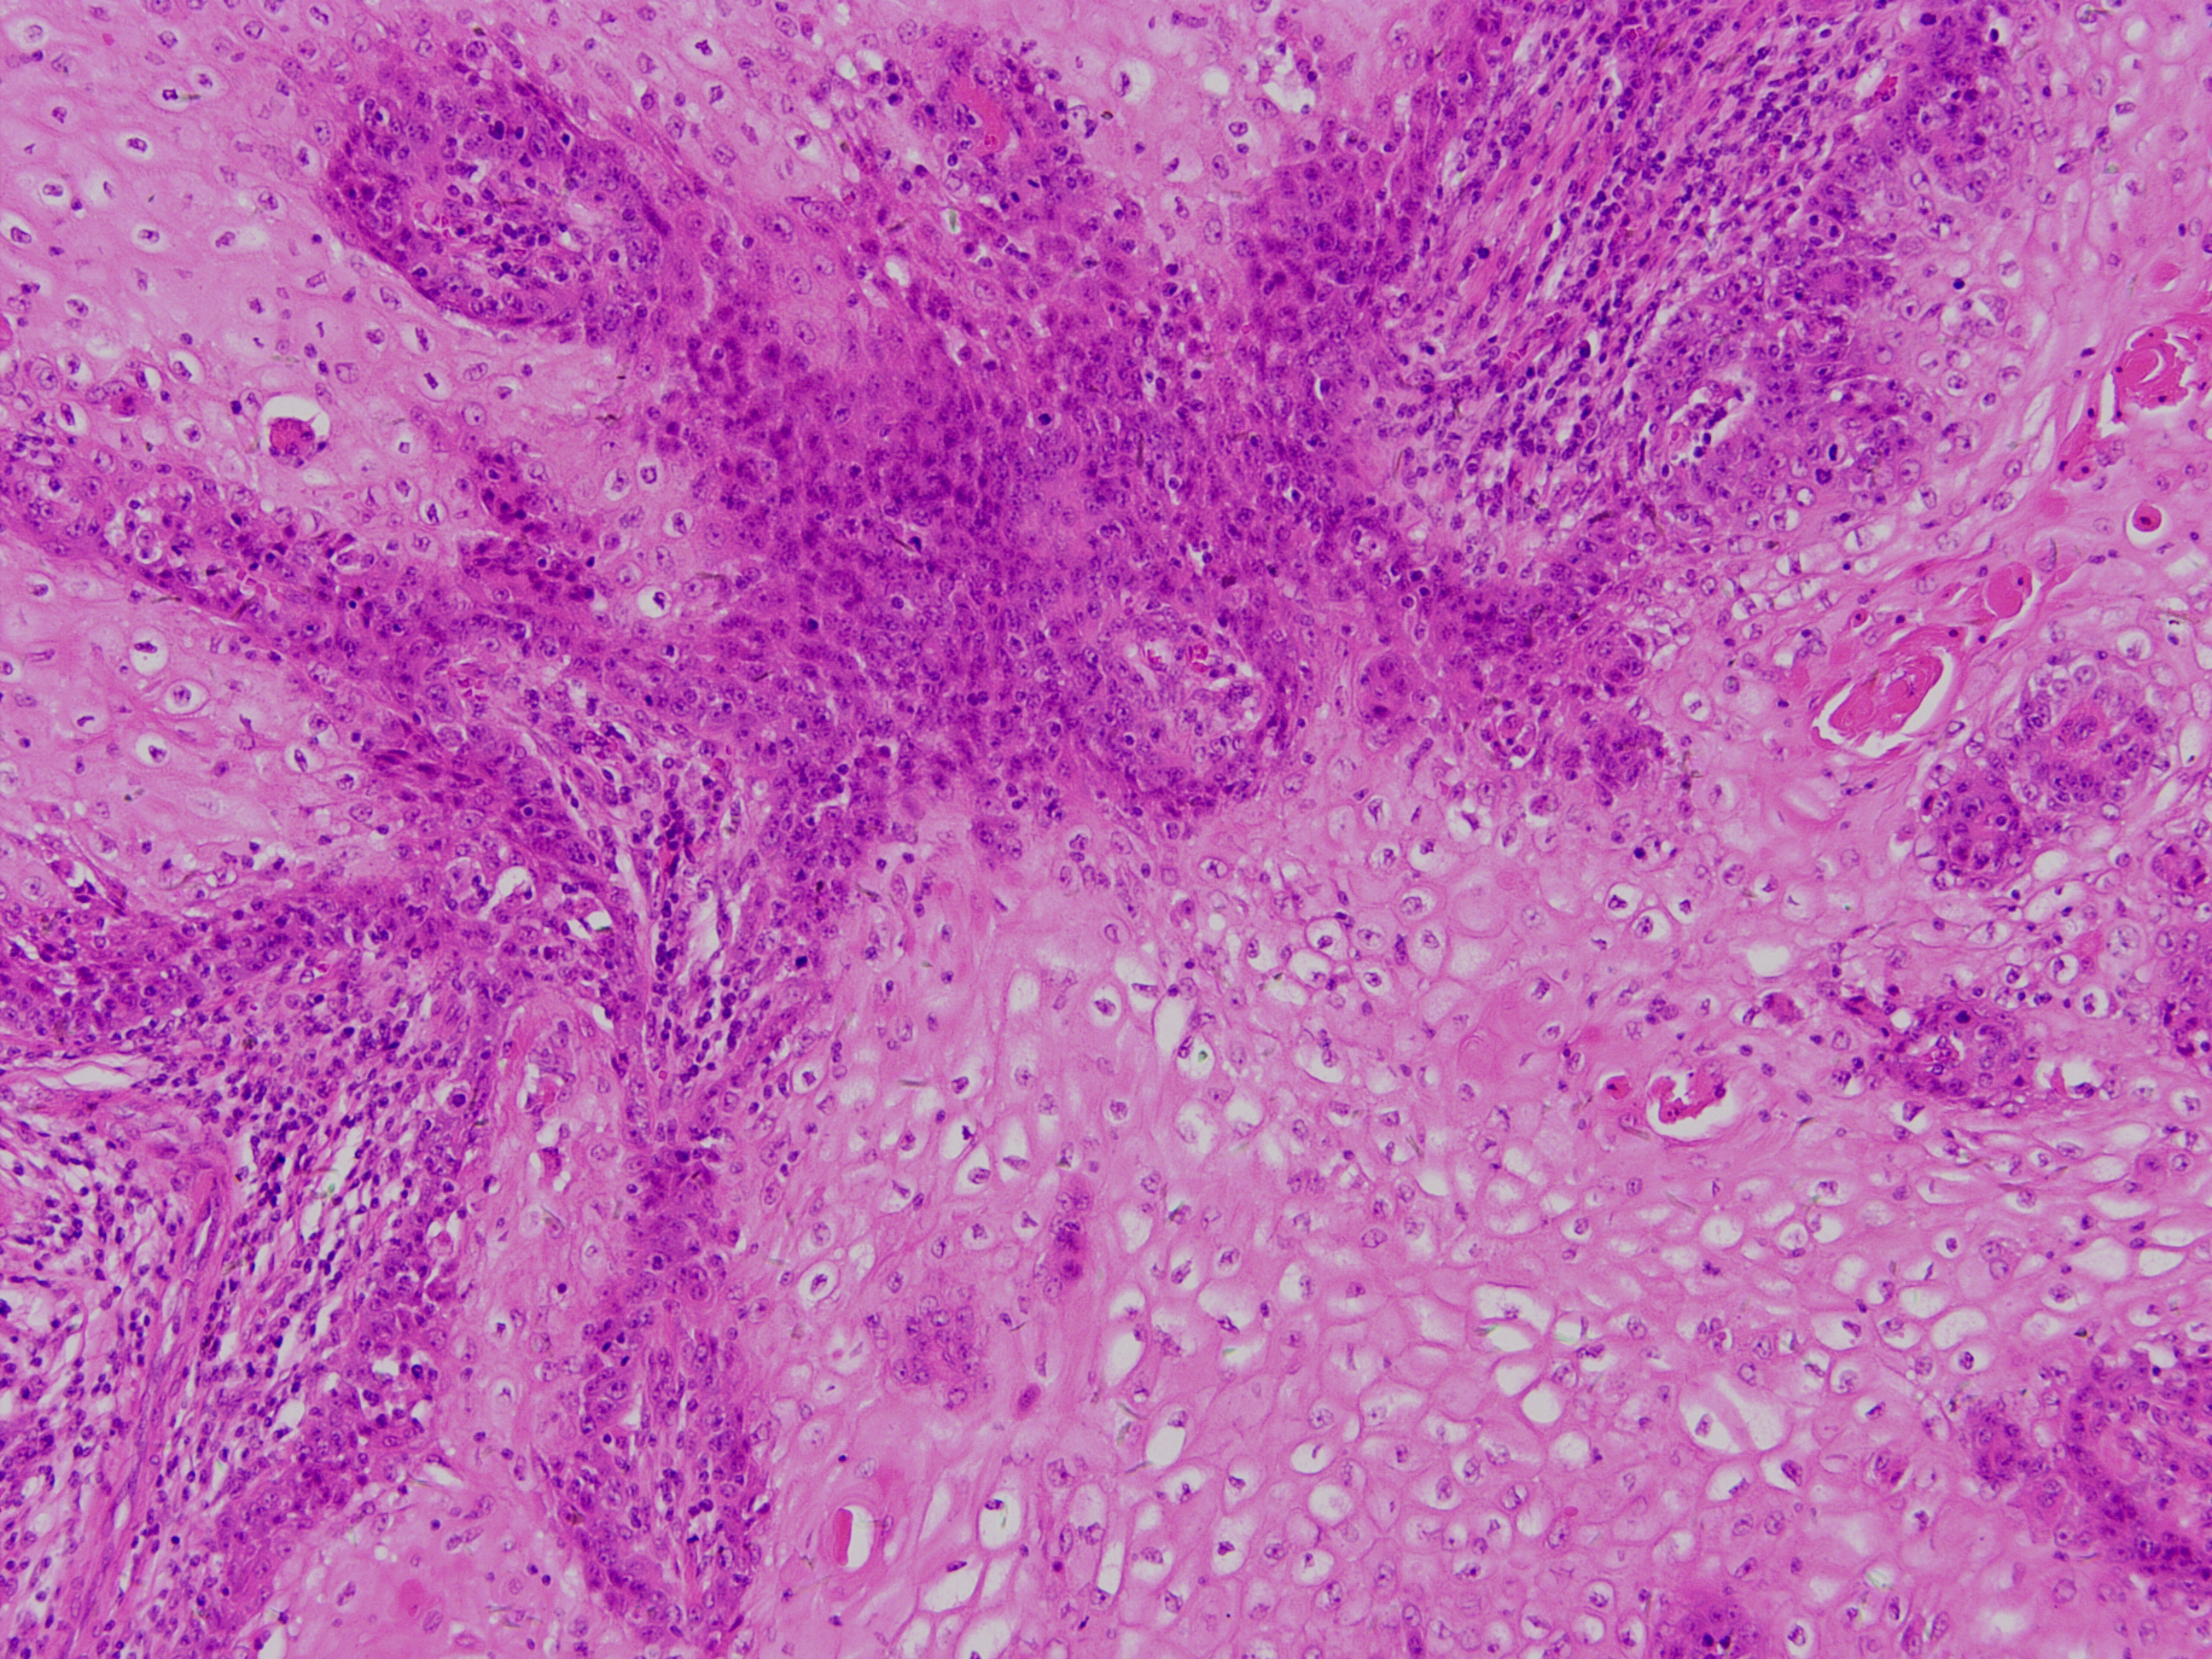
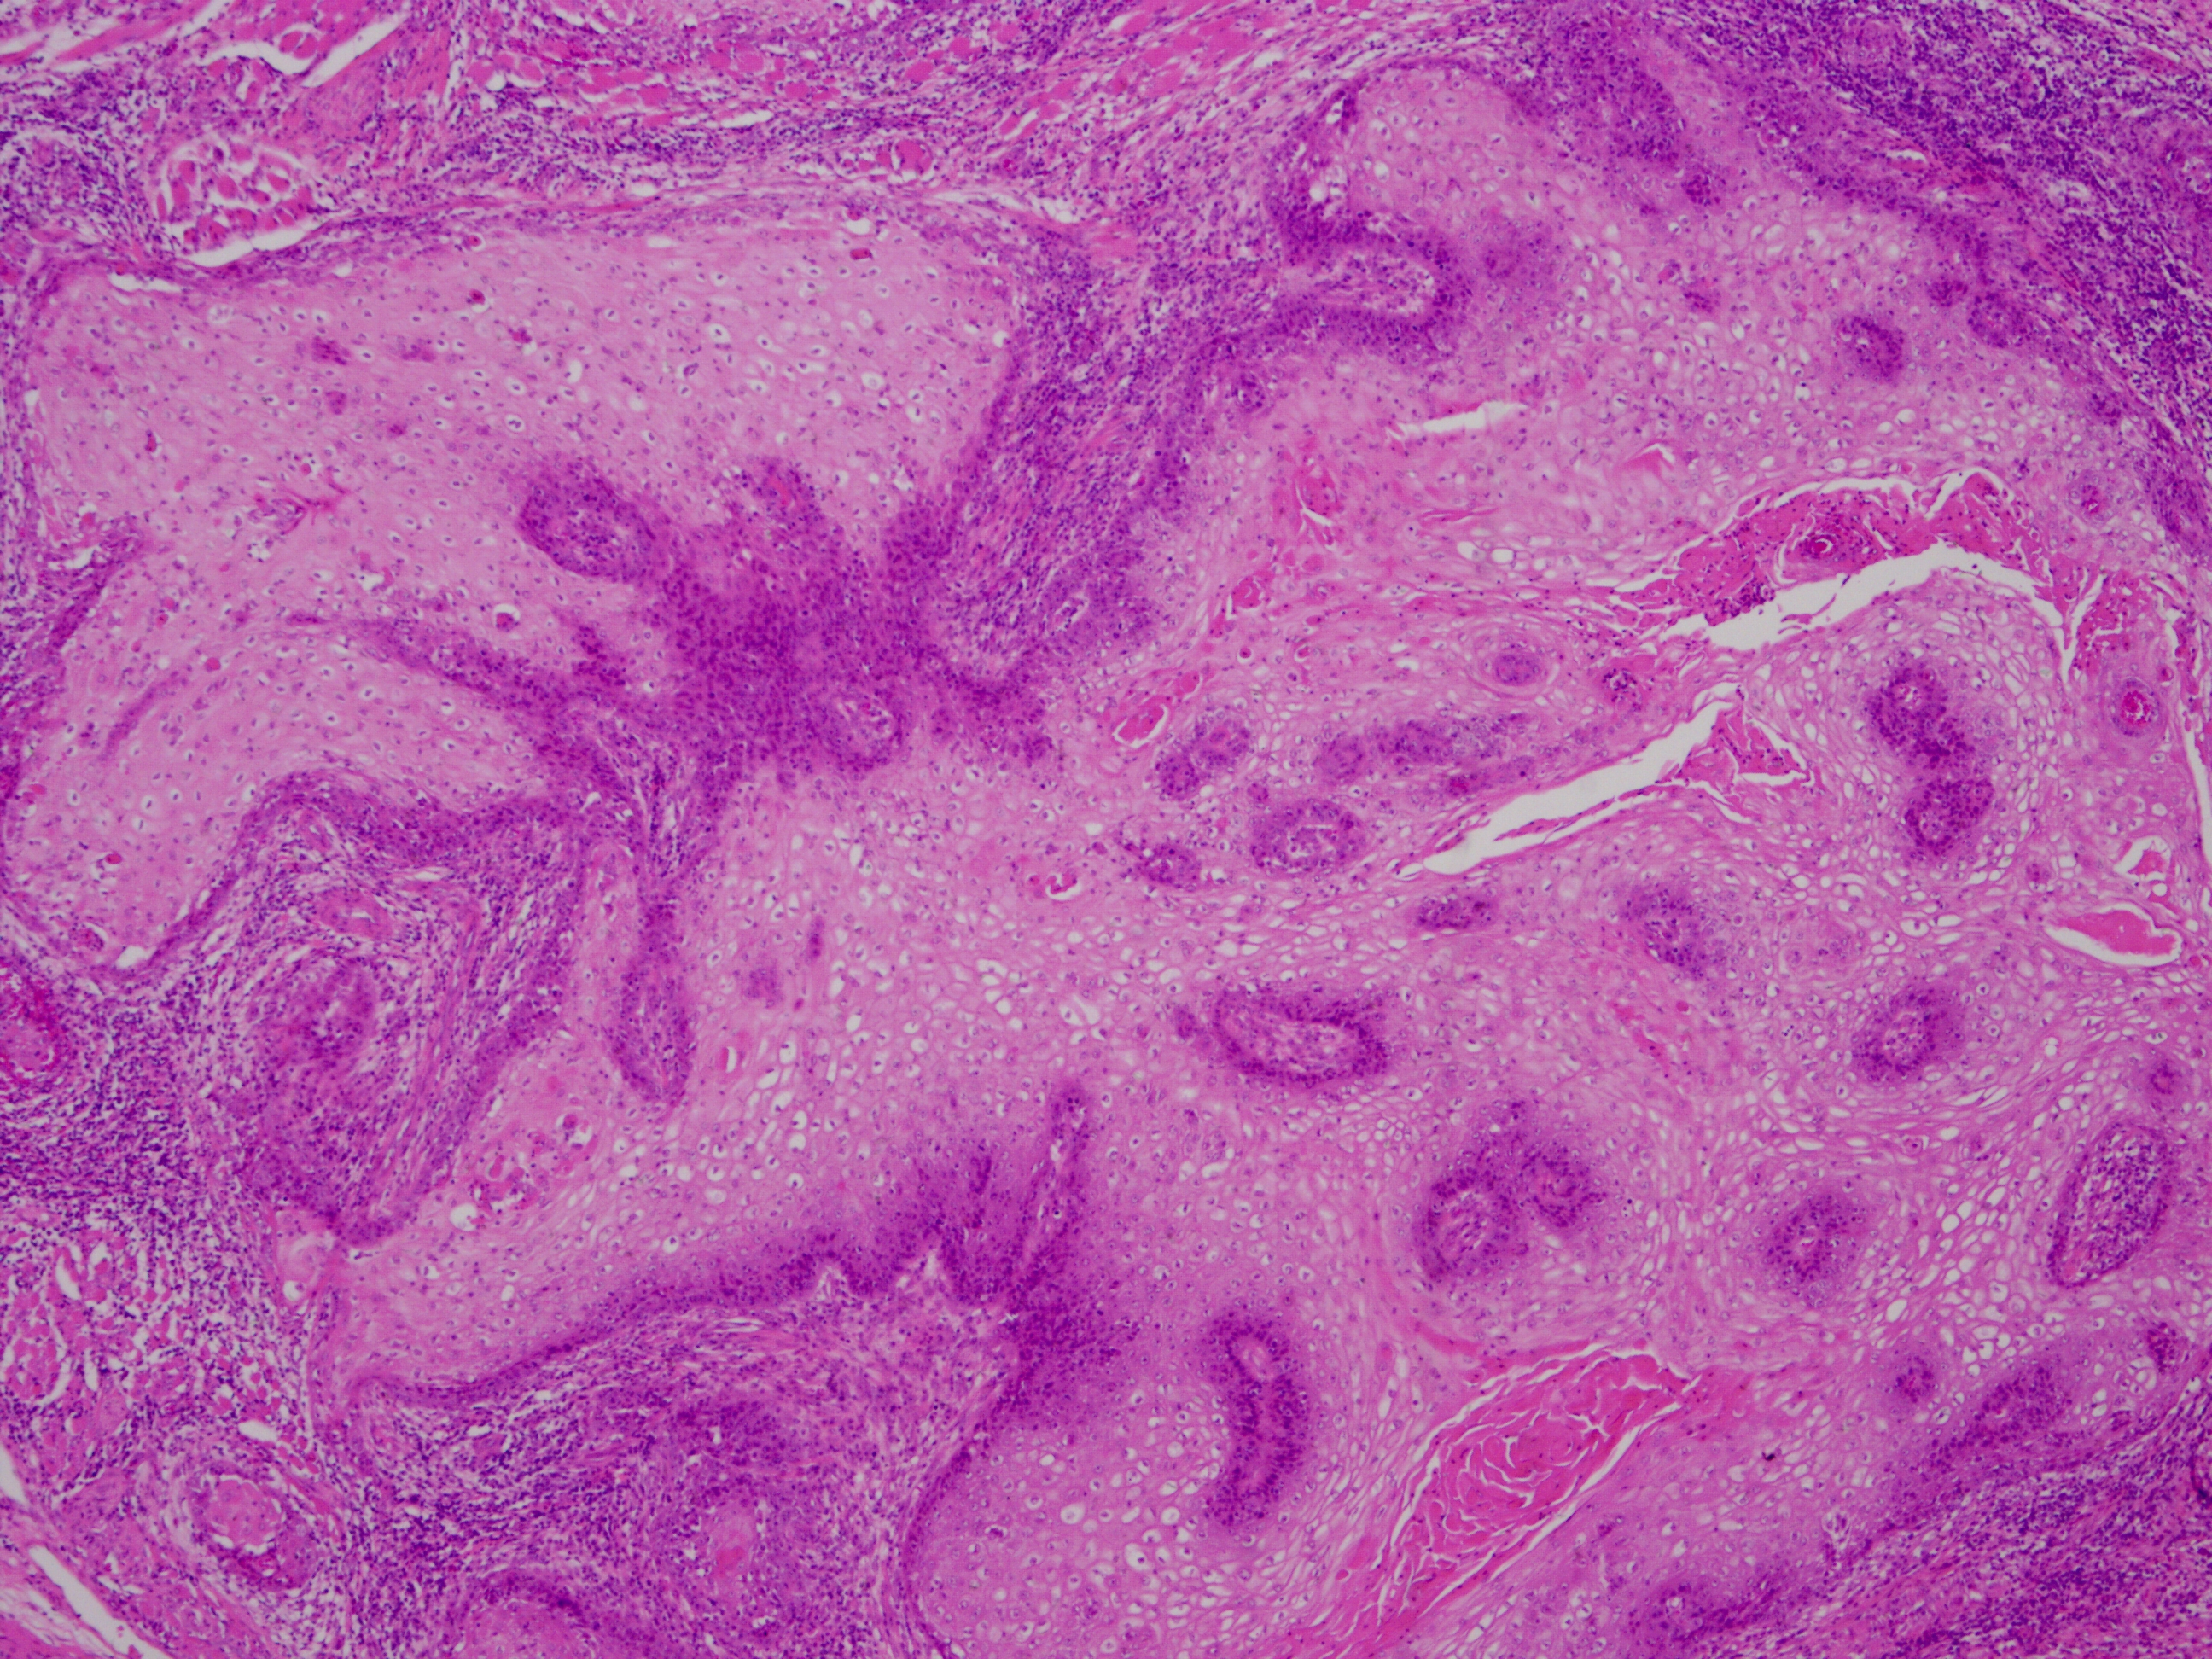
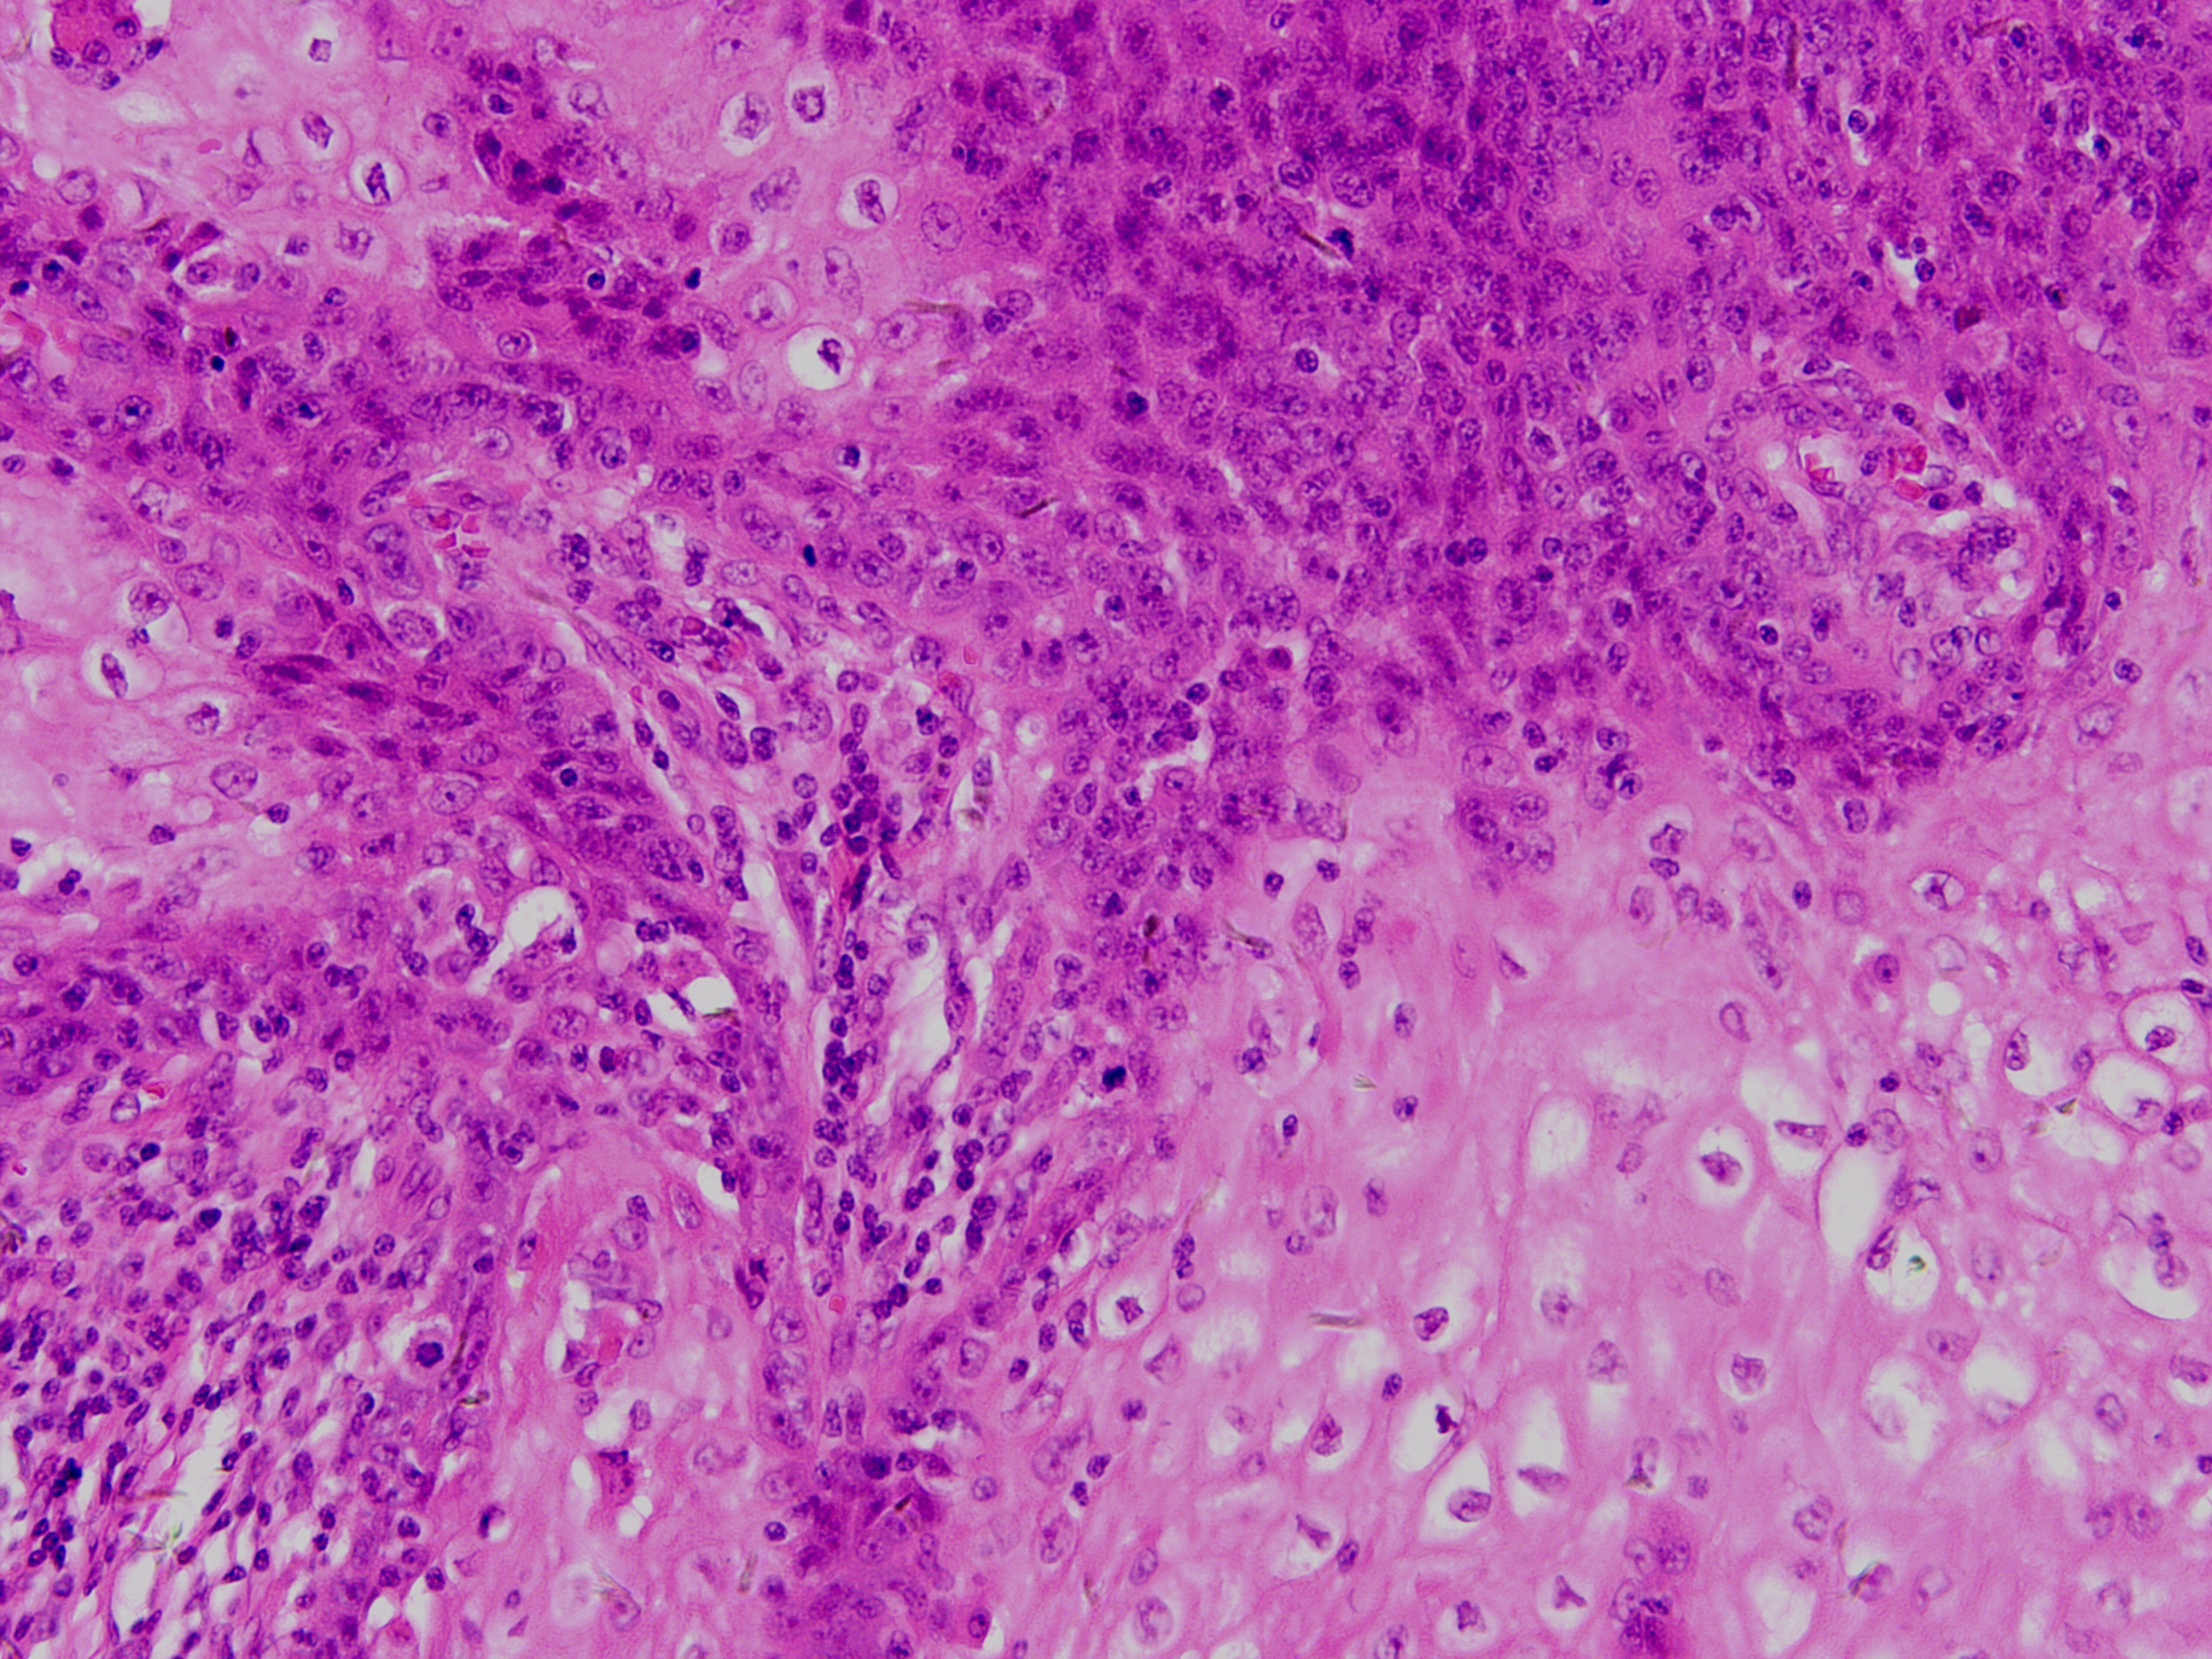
Formalin-fixed, paraffin-embedded tissue from the tongue, stained with H&E; three views of one area from the tumor core with objectives of 10×, 4× and 20×, in that order.
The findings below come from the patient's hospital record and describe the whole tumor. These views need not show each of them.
The tumor was diagnosed as oral squamous cell carcinoma, well differentiated. No evidence of vascular invasion, perineural invasion or regional lymph node metastasis is recorded. The resection margin was clear of tumor.